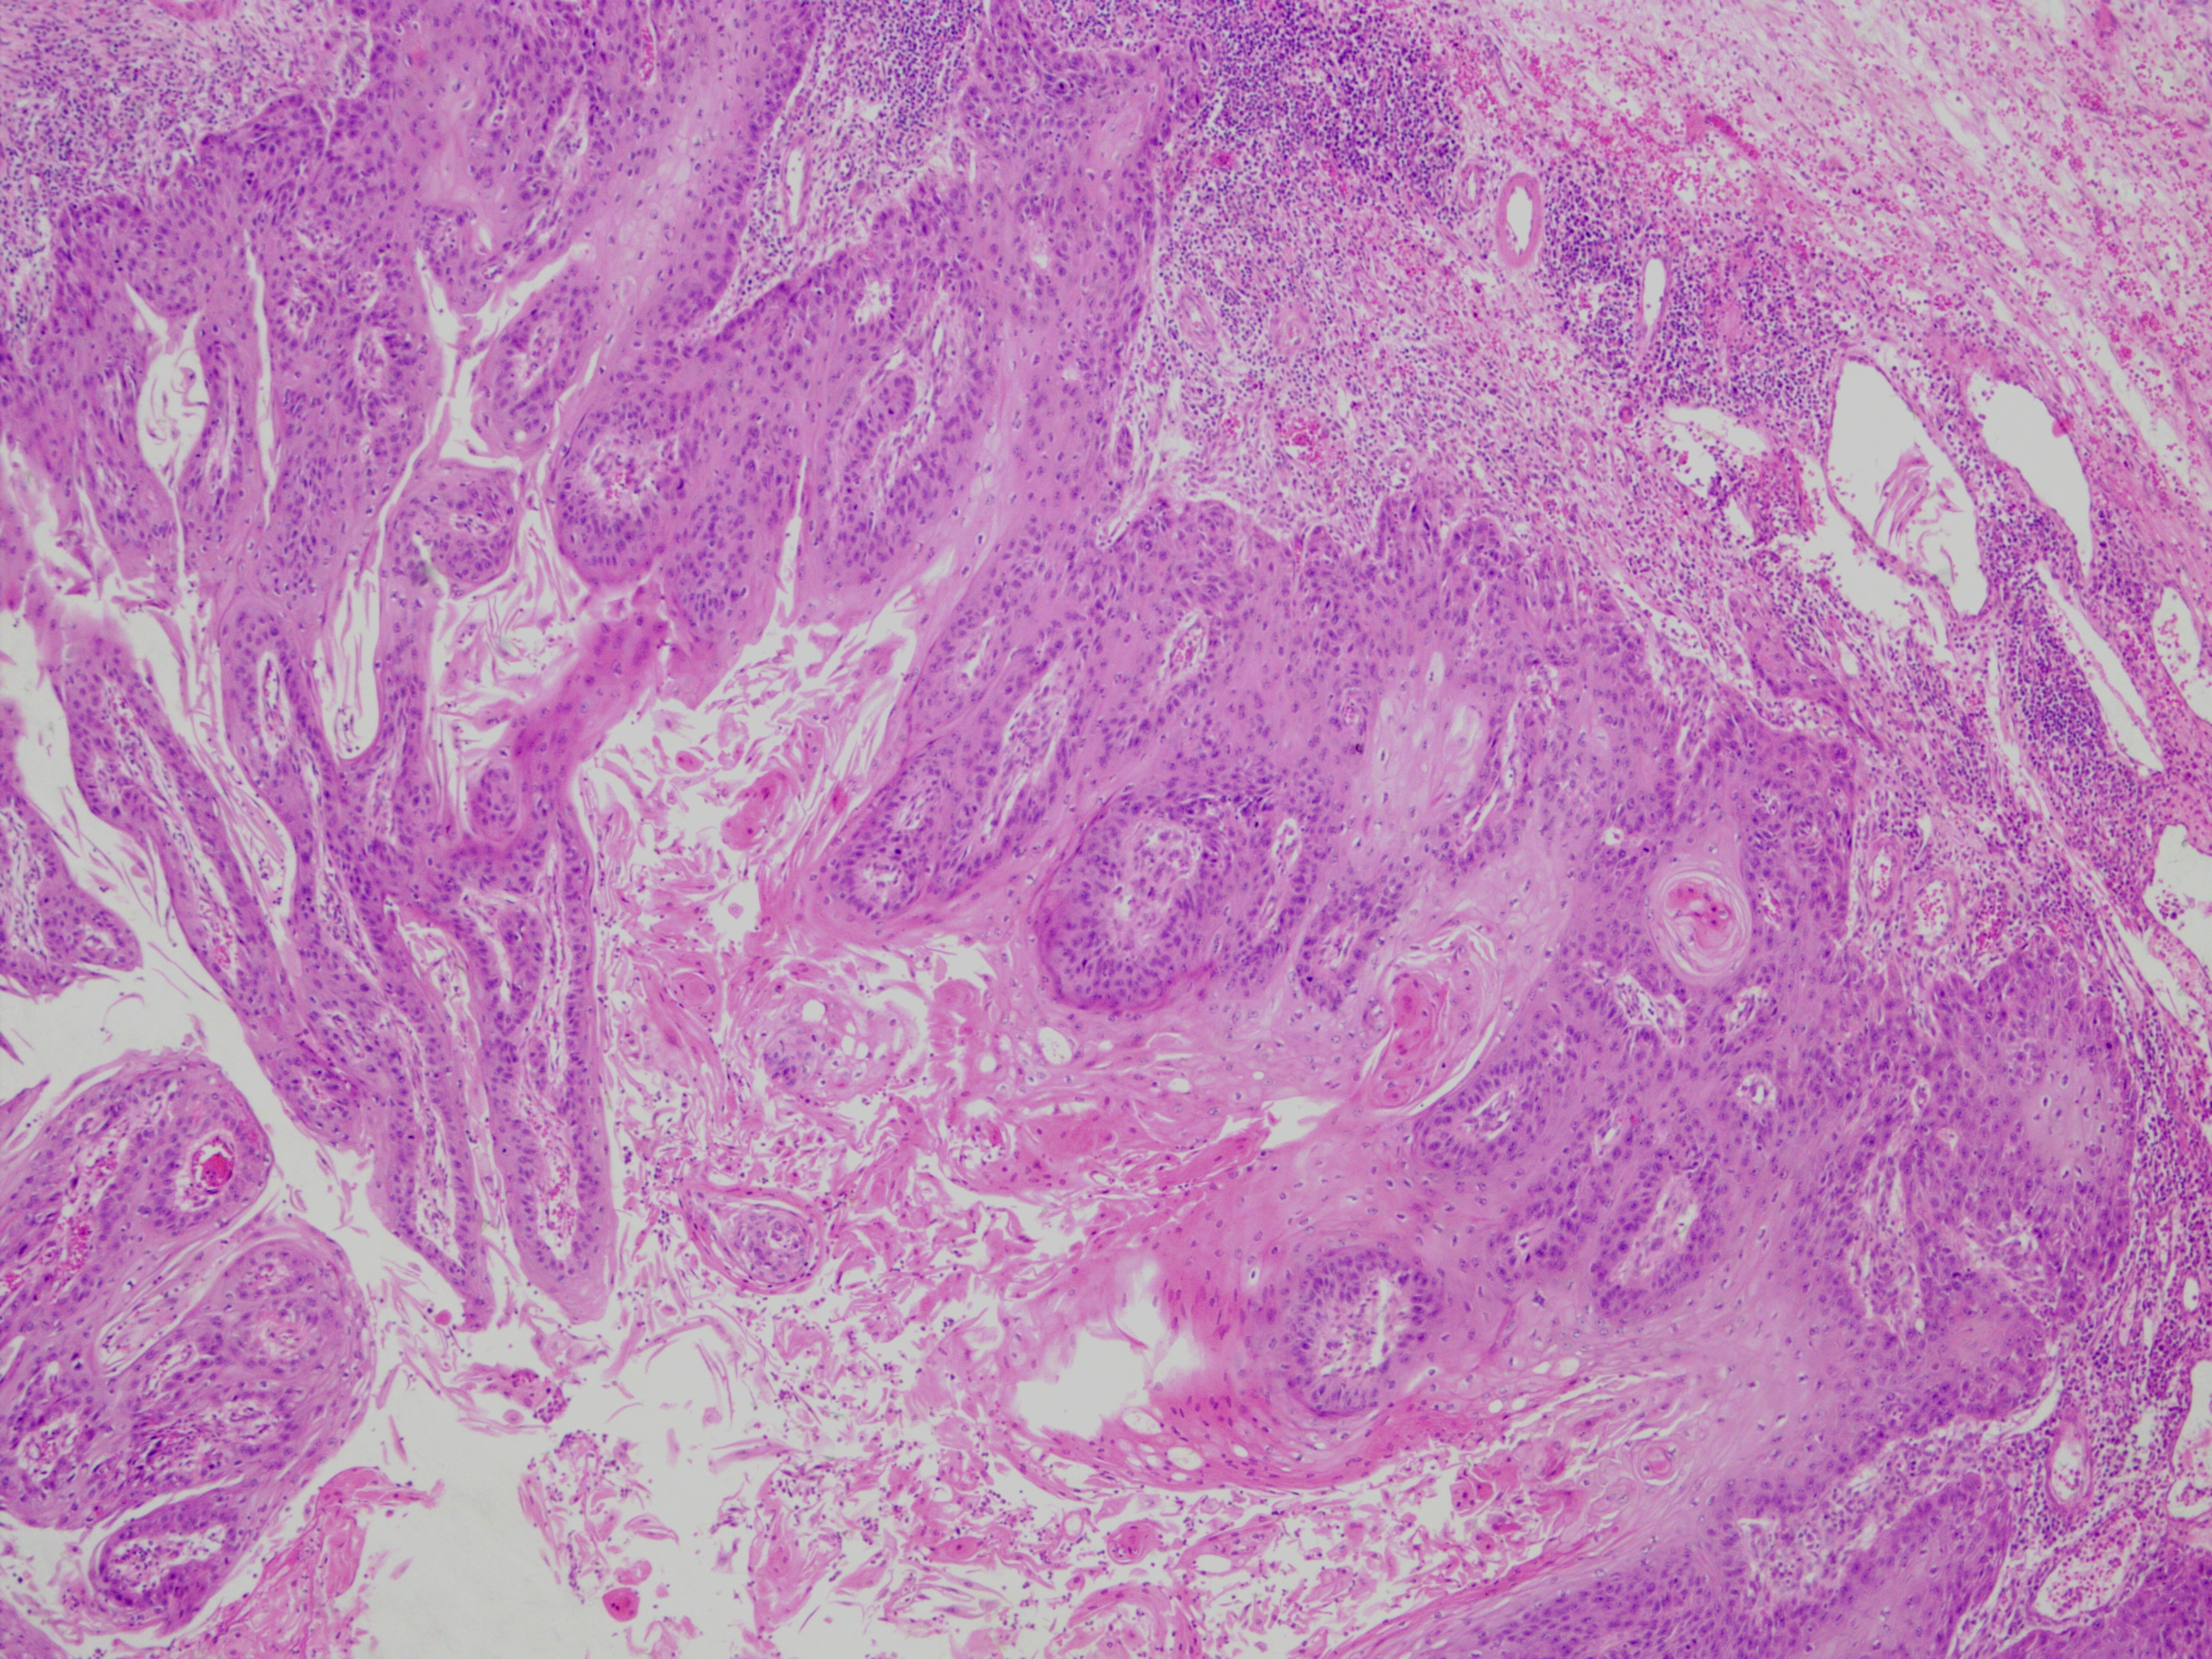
Above: original magnification x40.
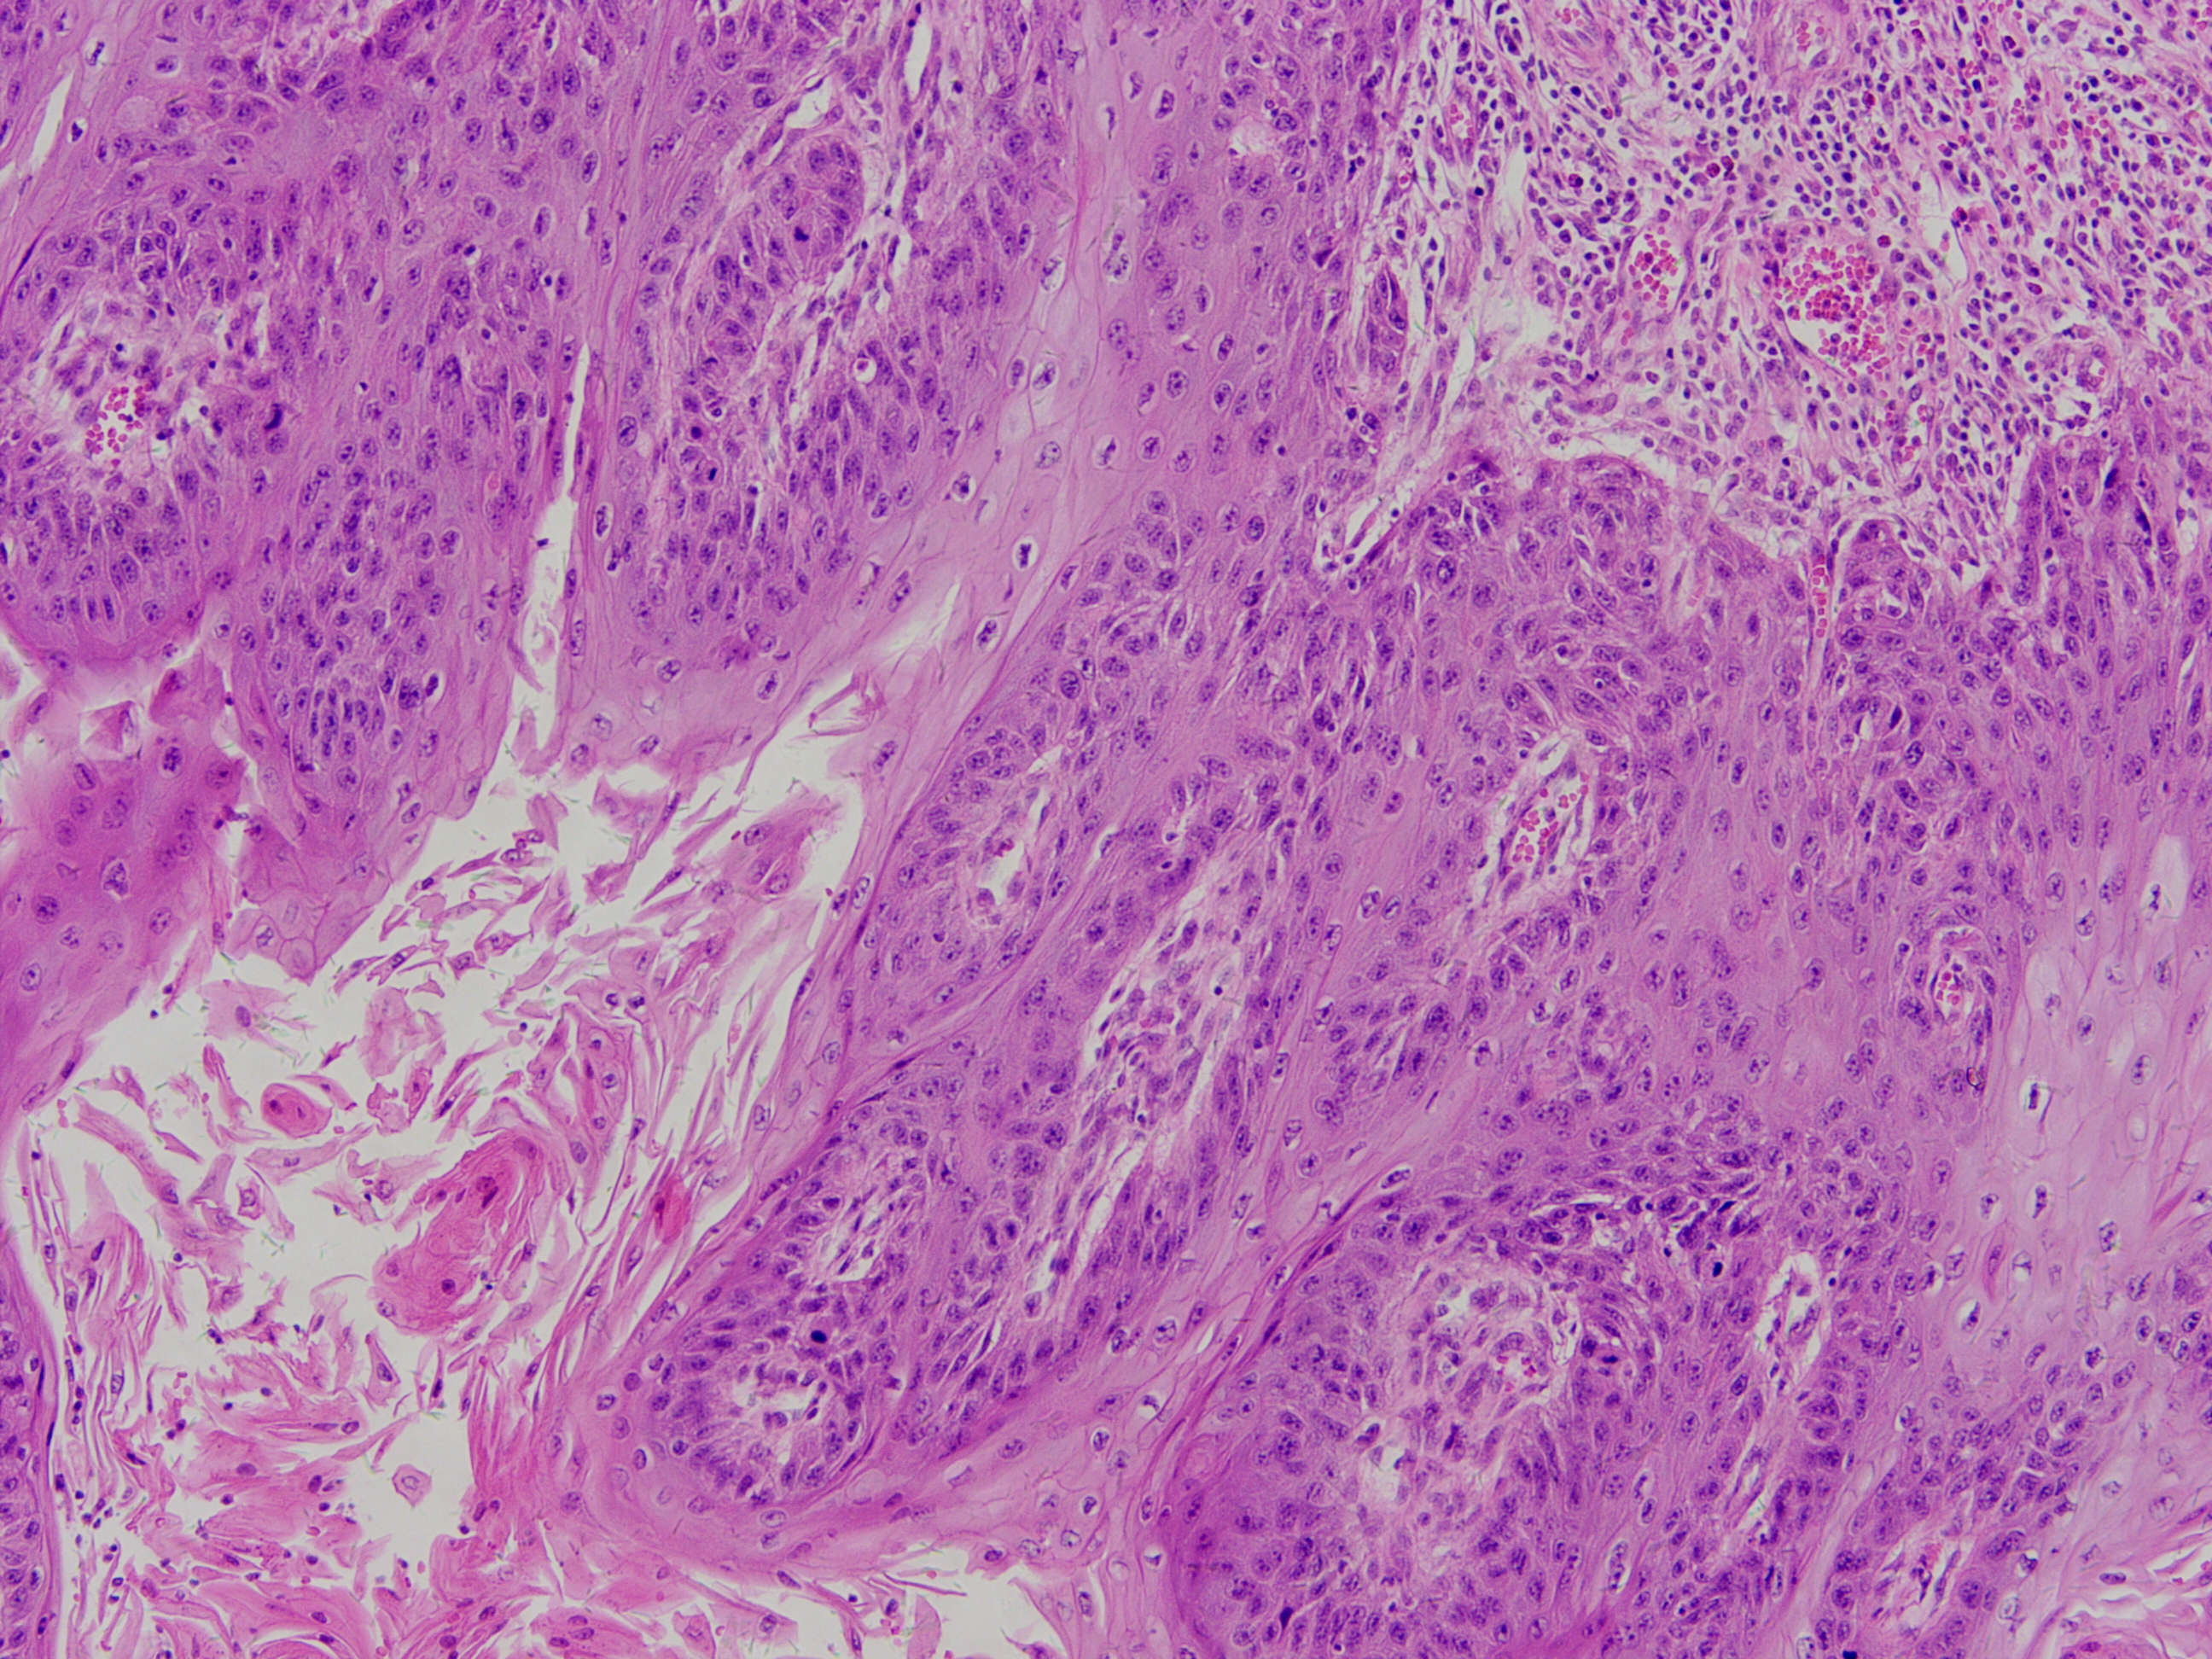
Above: original magnification x100.
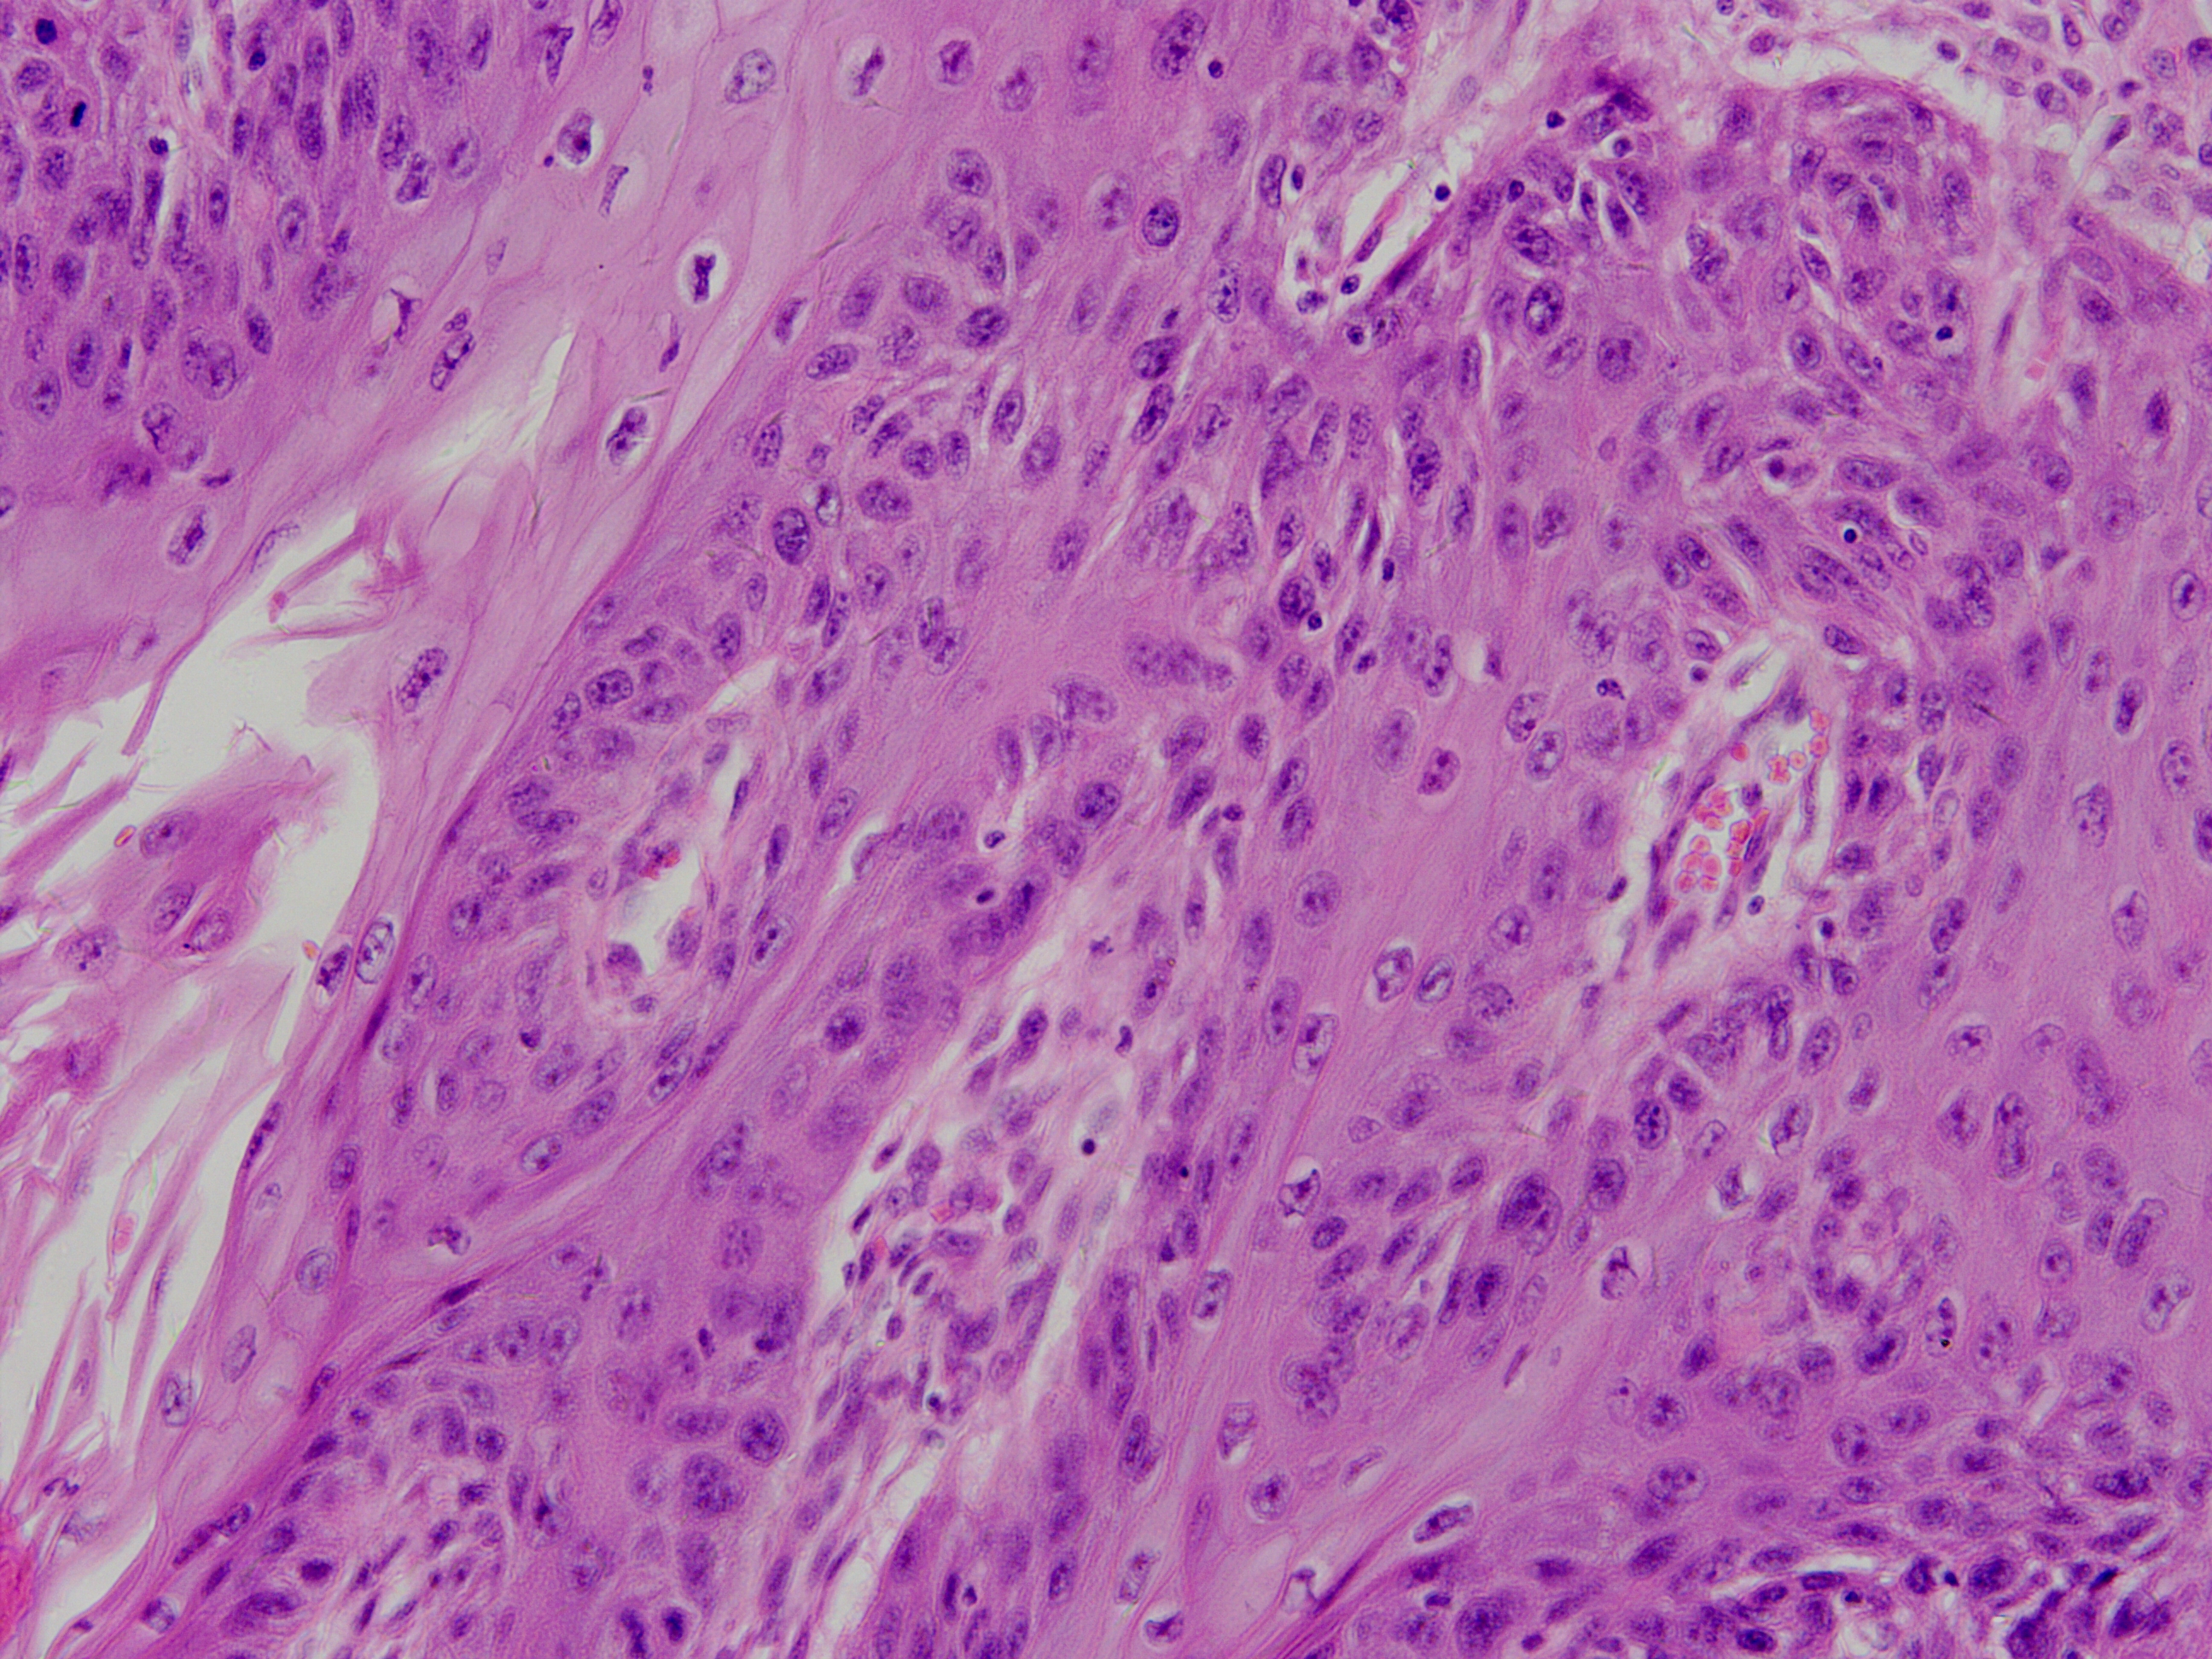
Above: original magnification x200.
Hematoxylin and eosin section from the gingiva or jaw, with the lesion photographed through the microscope.
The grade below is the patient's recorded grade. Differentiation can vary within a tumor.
The tumor was diagnosed as well differentiated squamous cell carcinoma (G1).